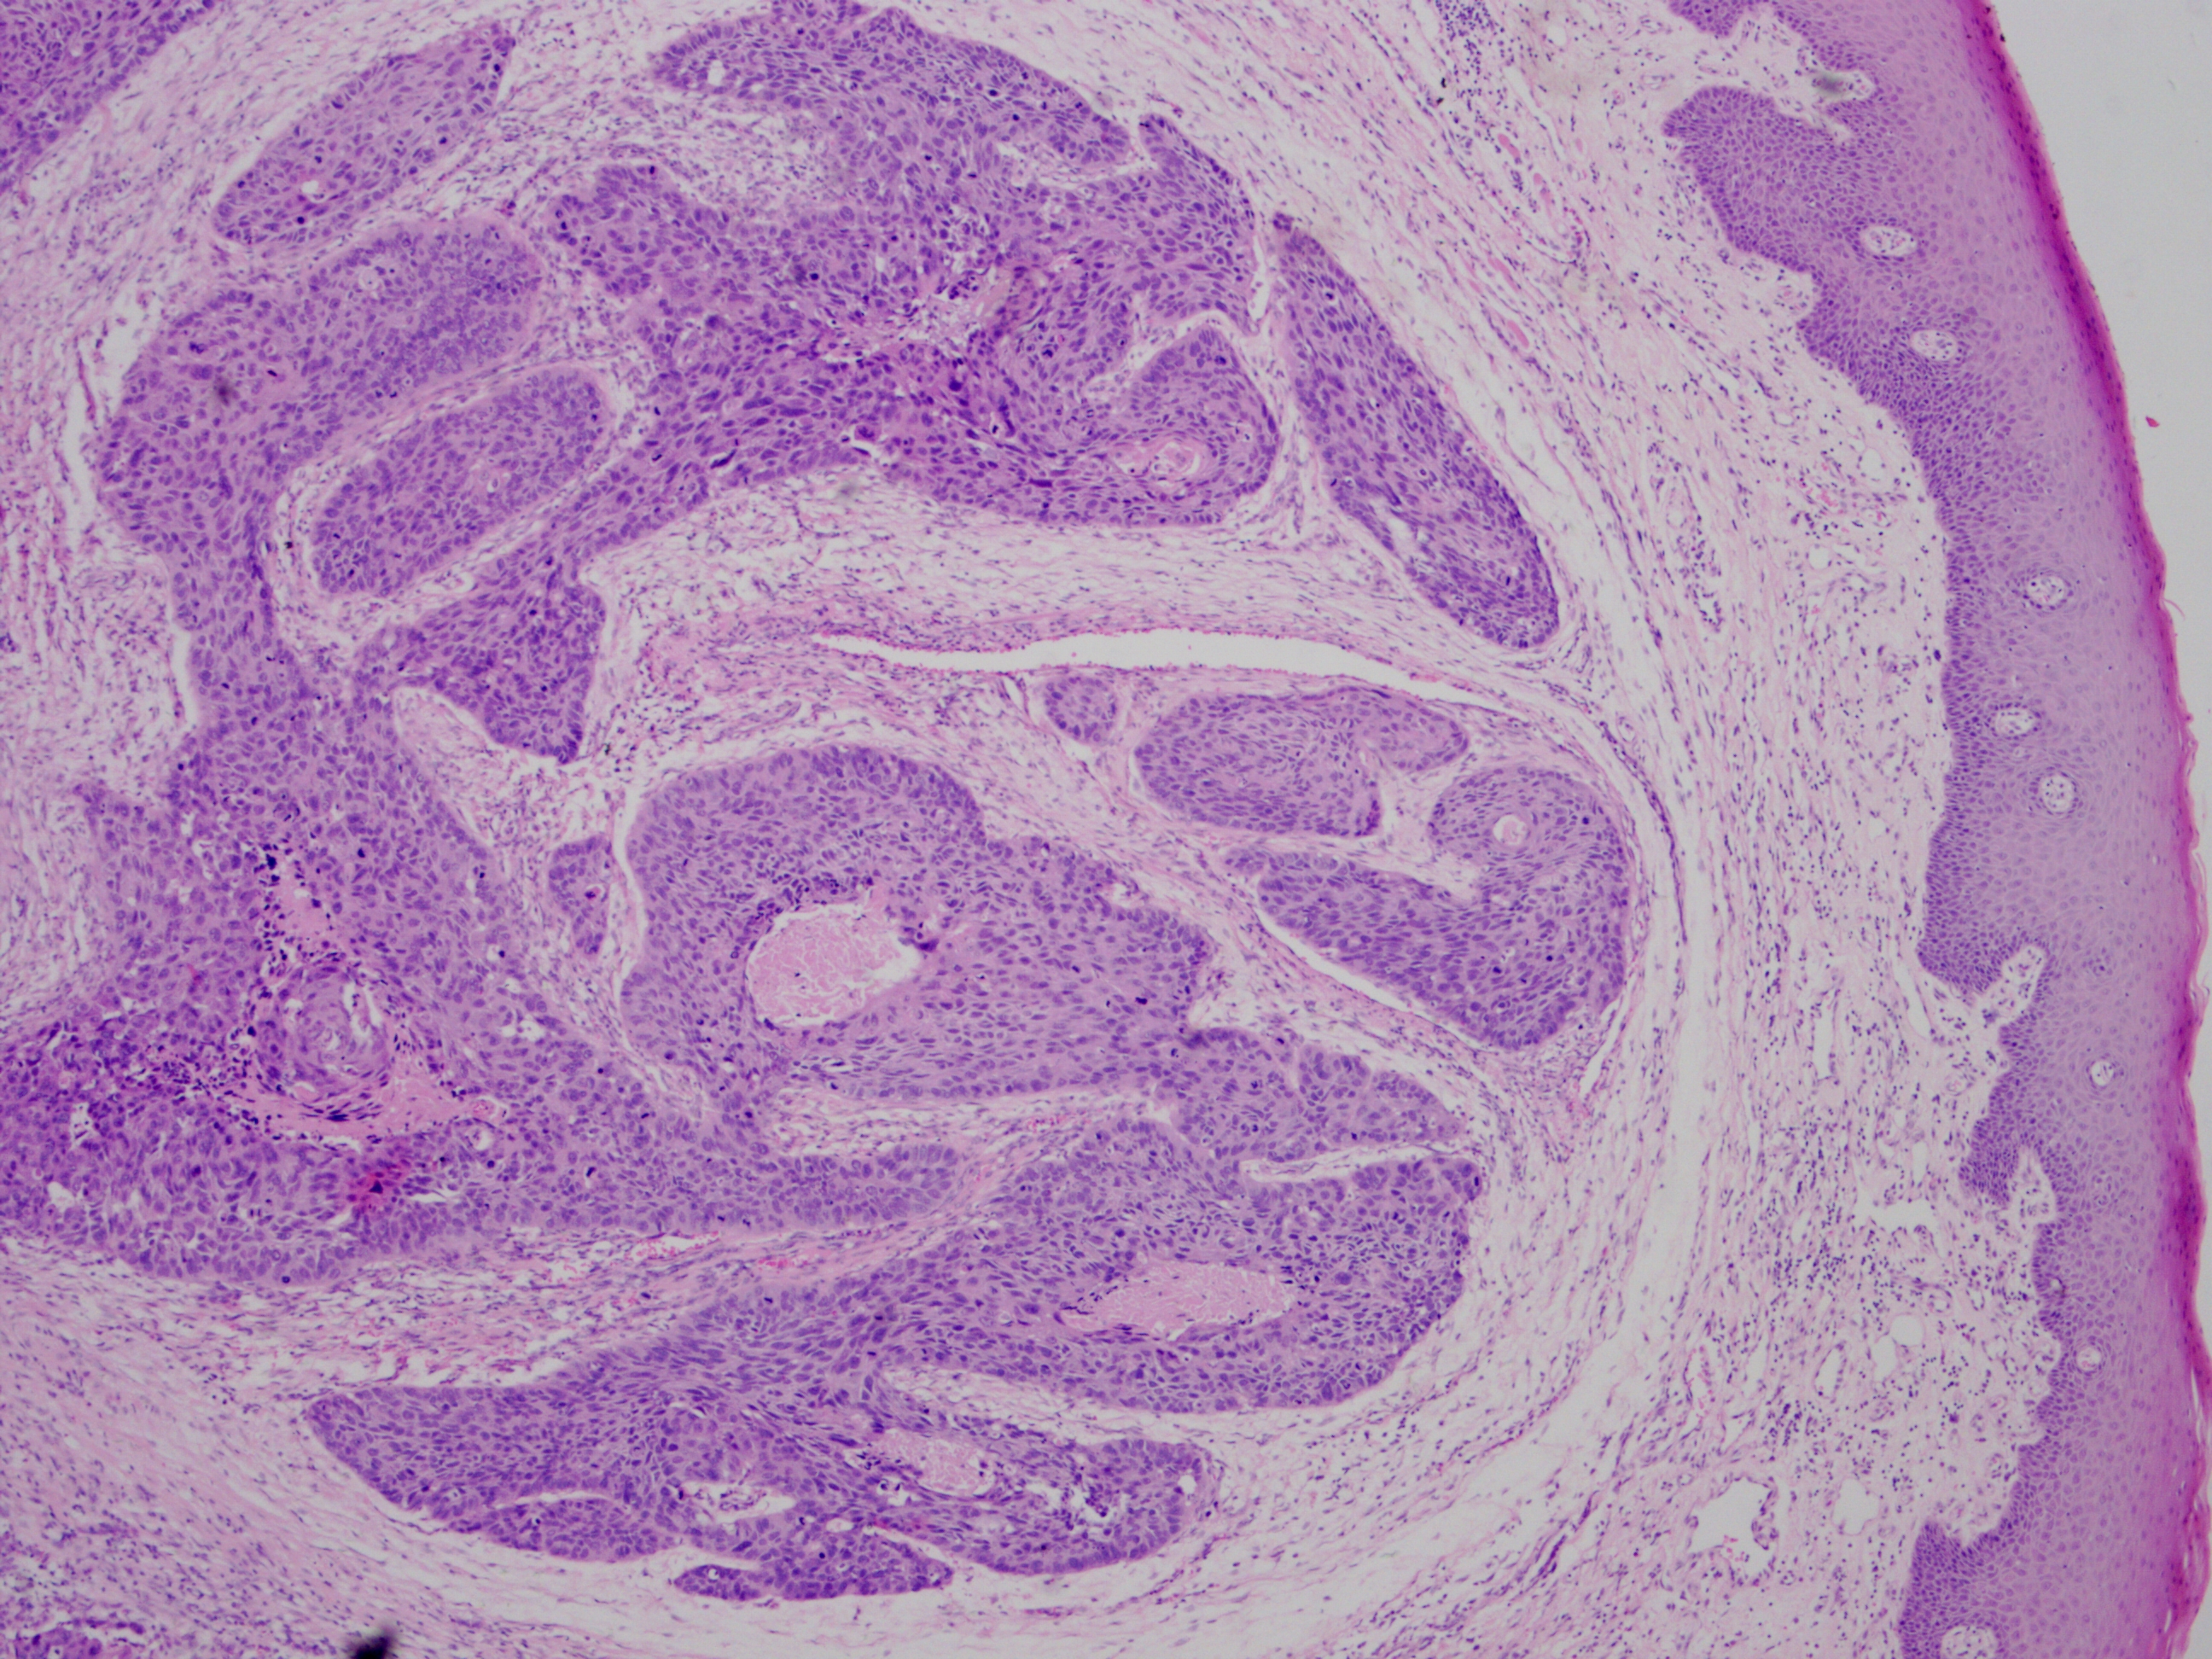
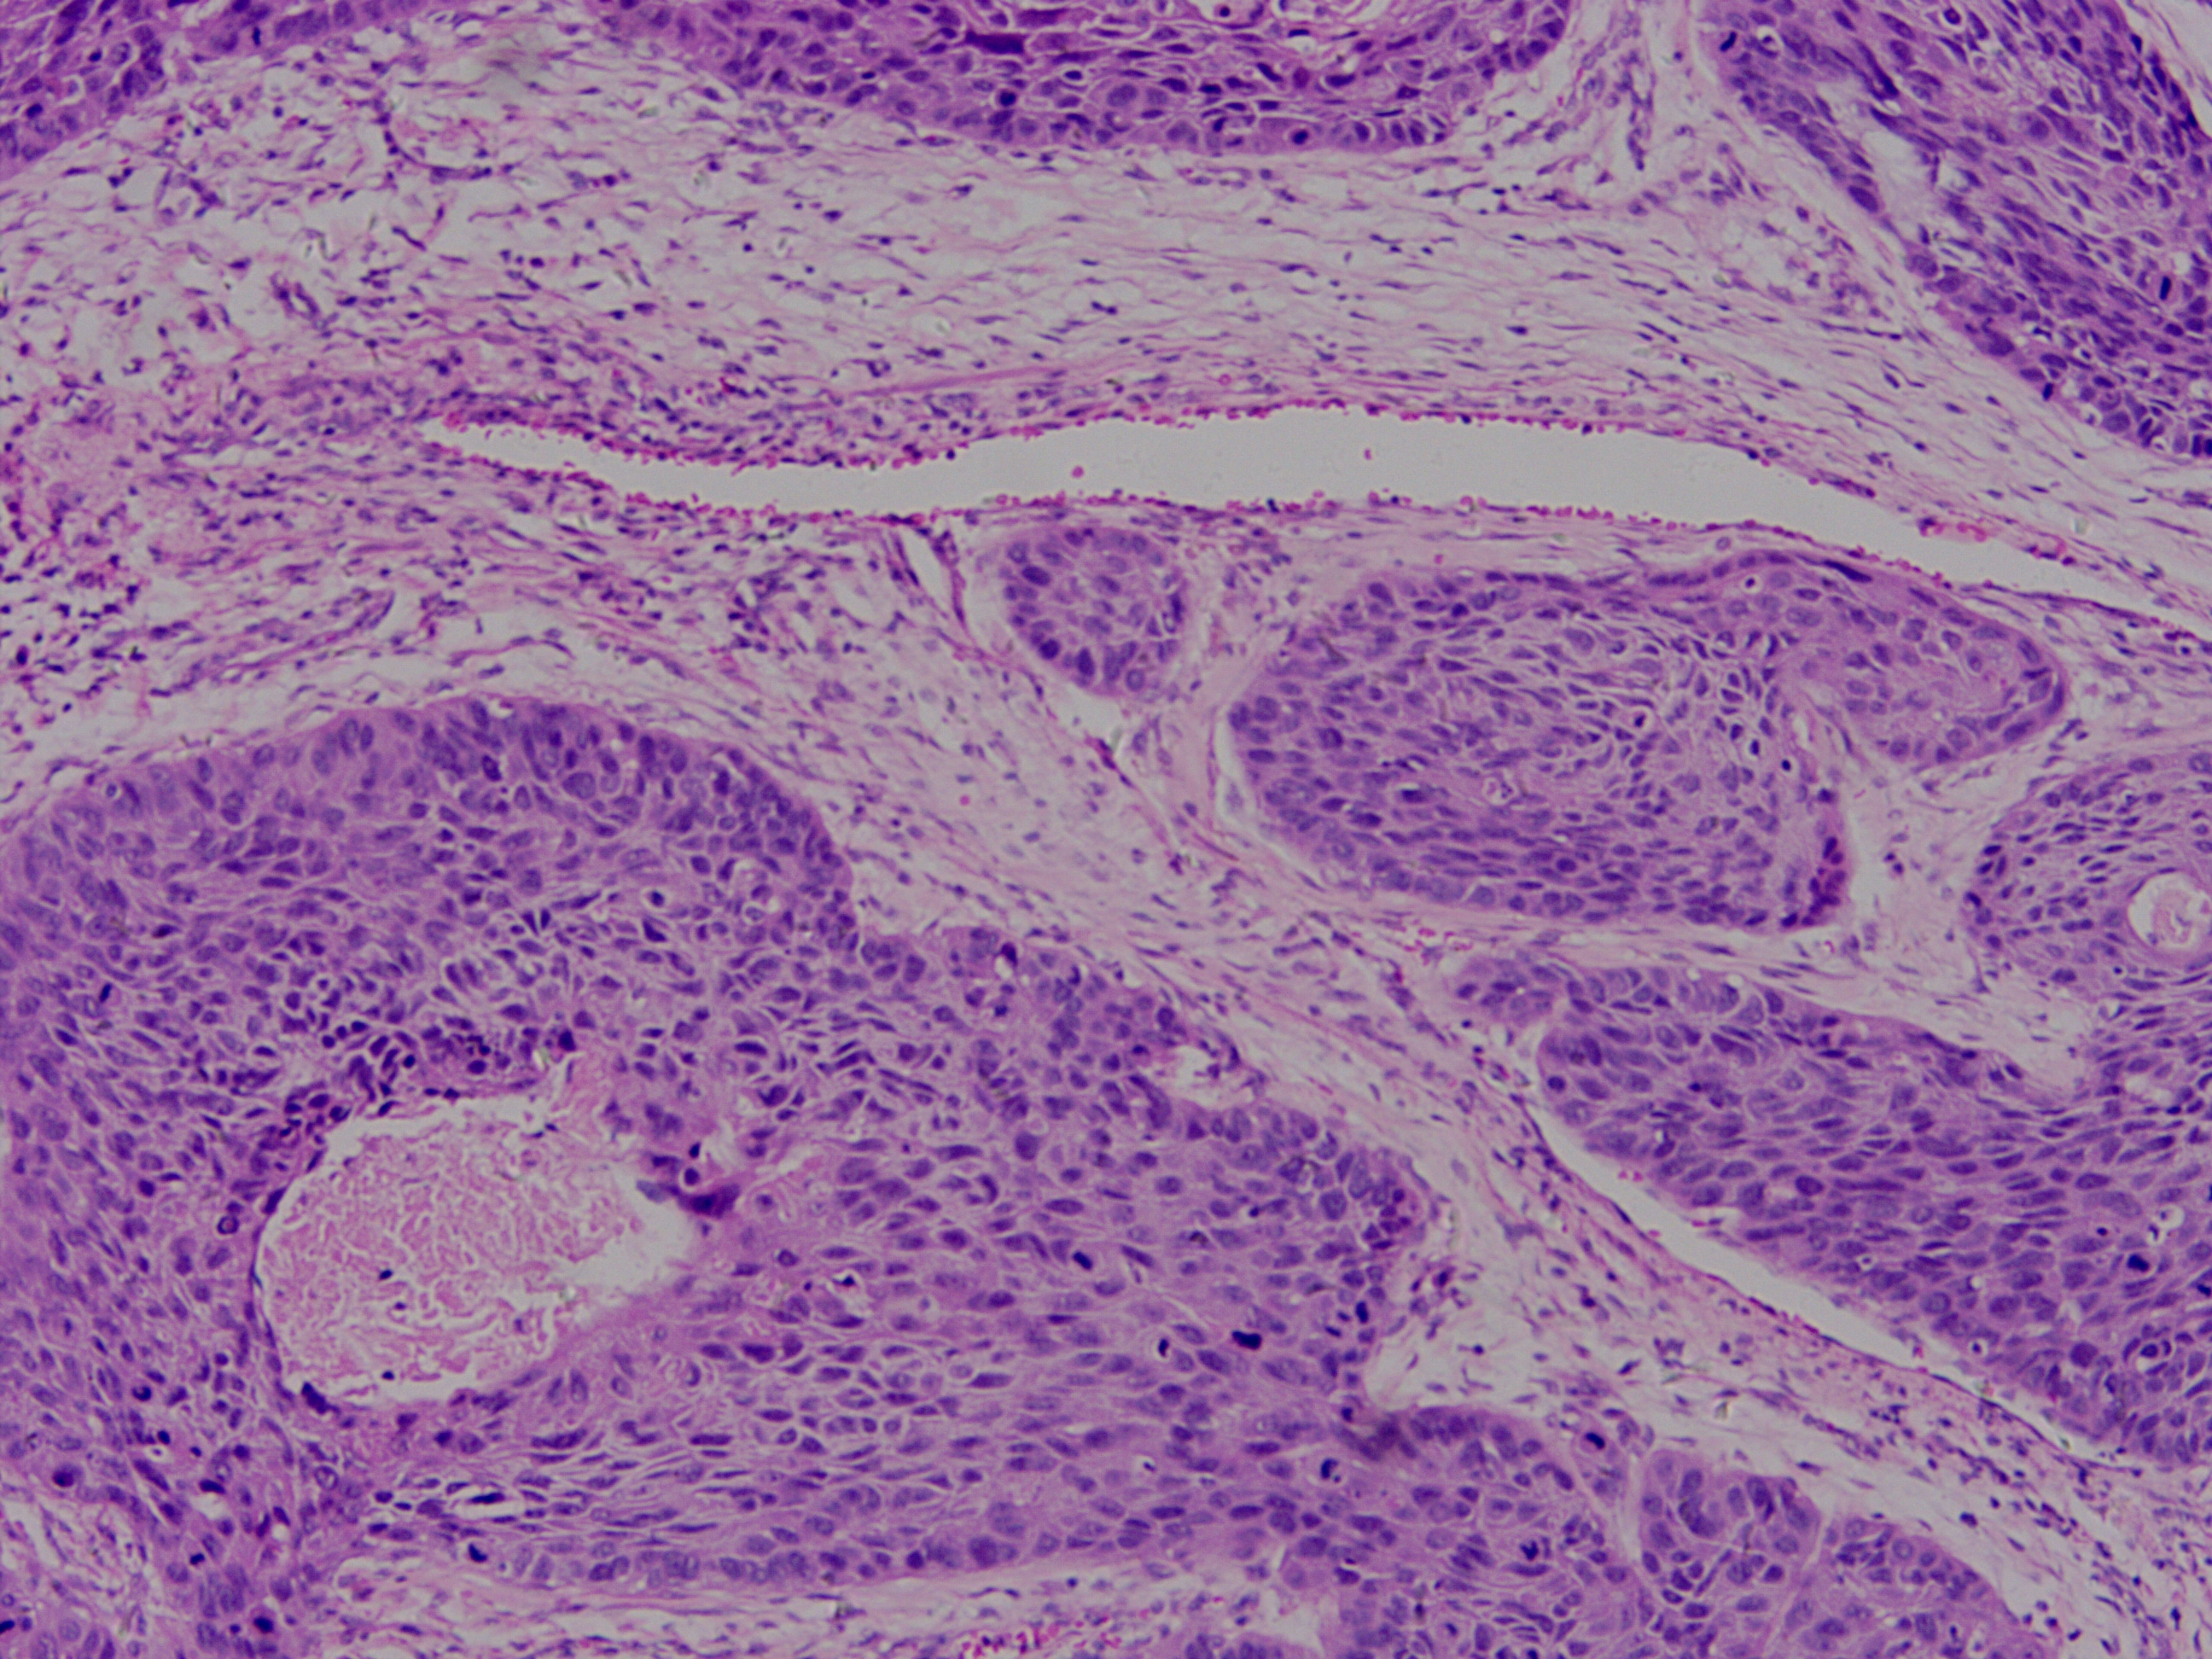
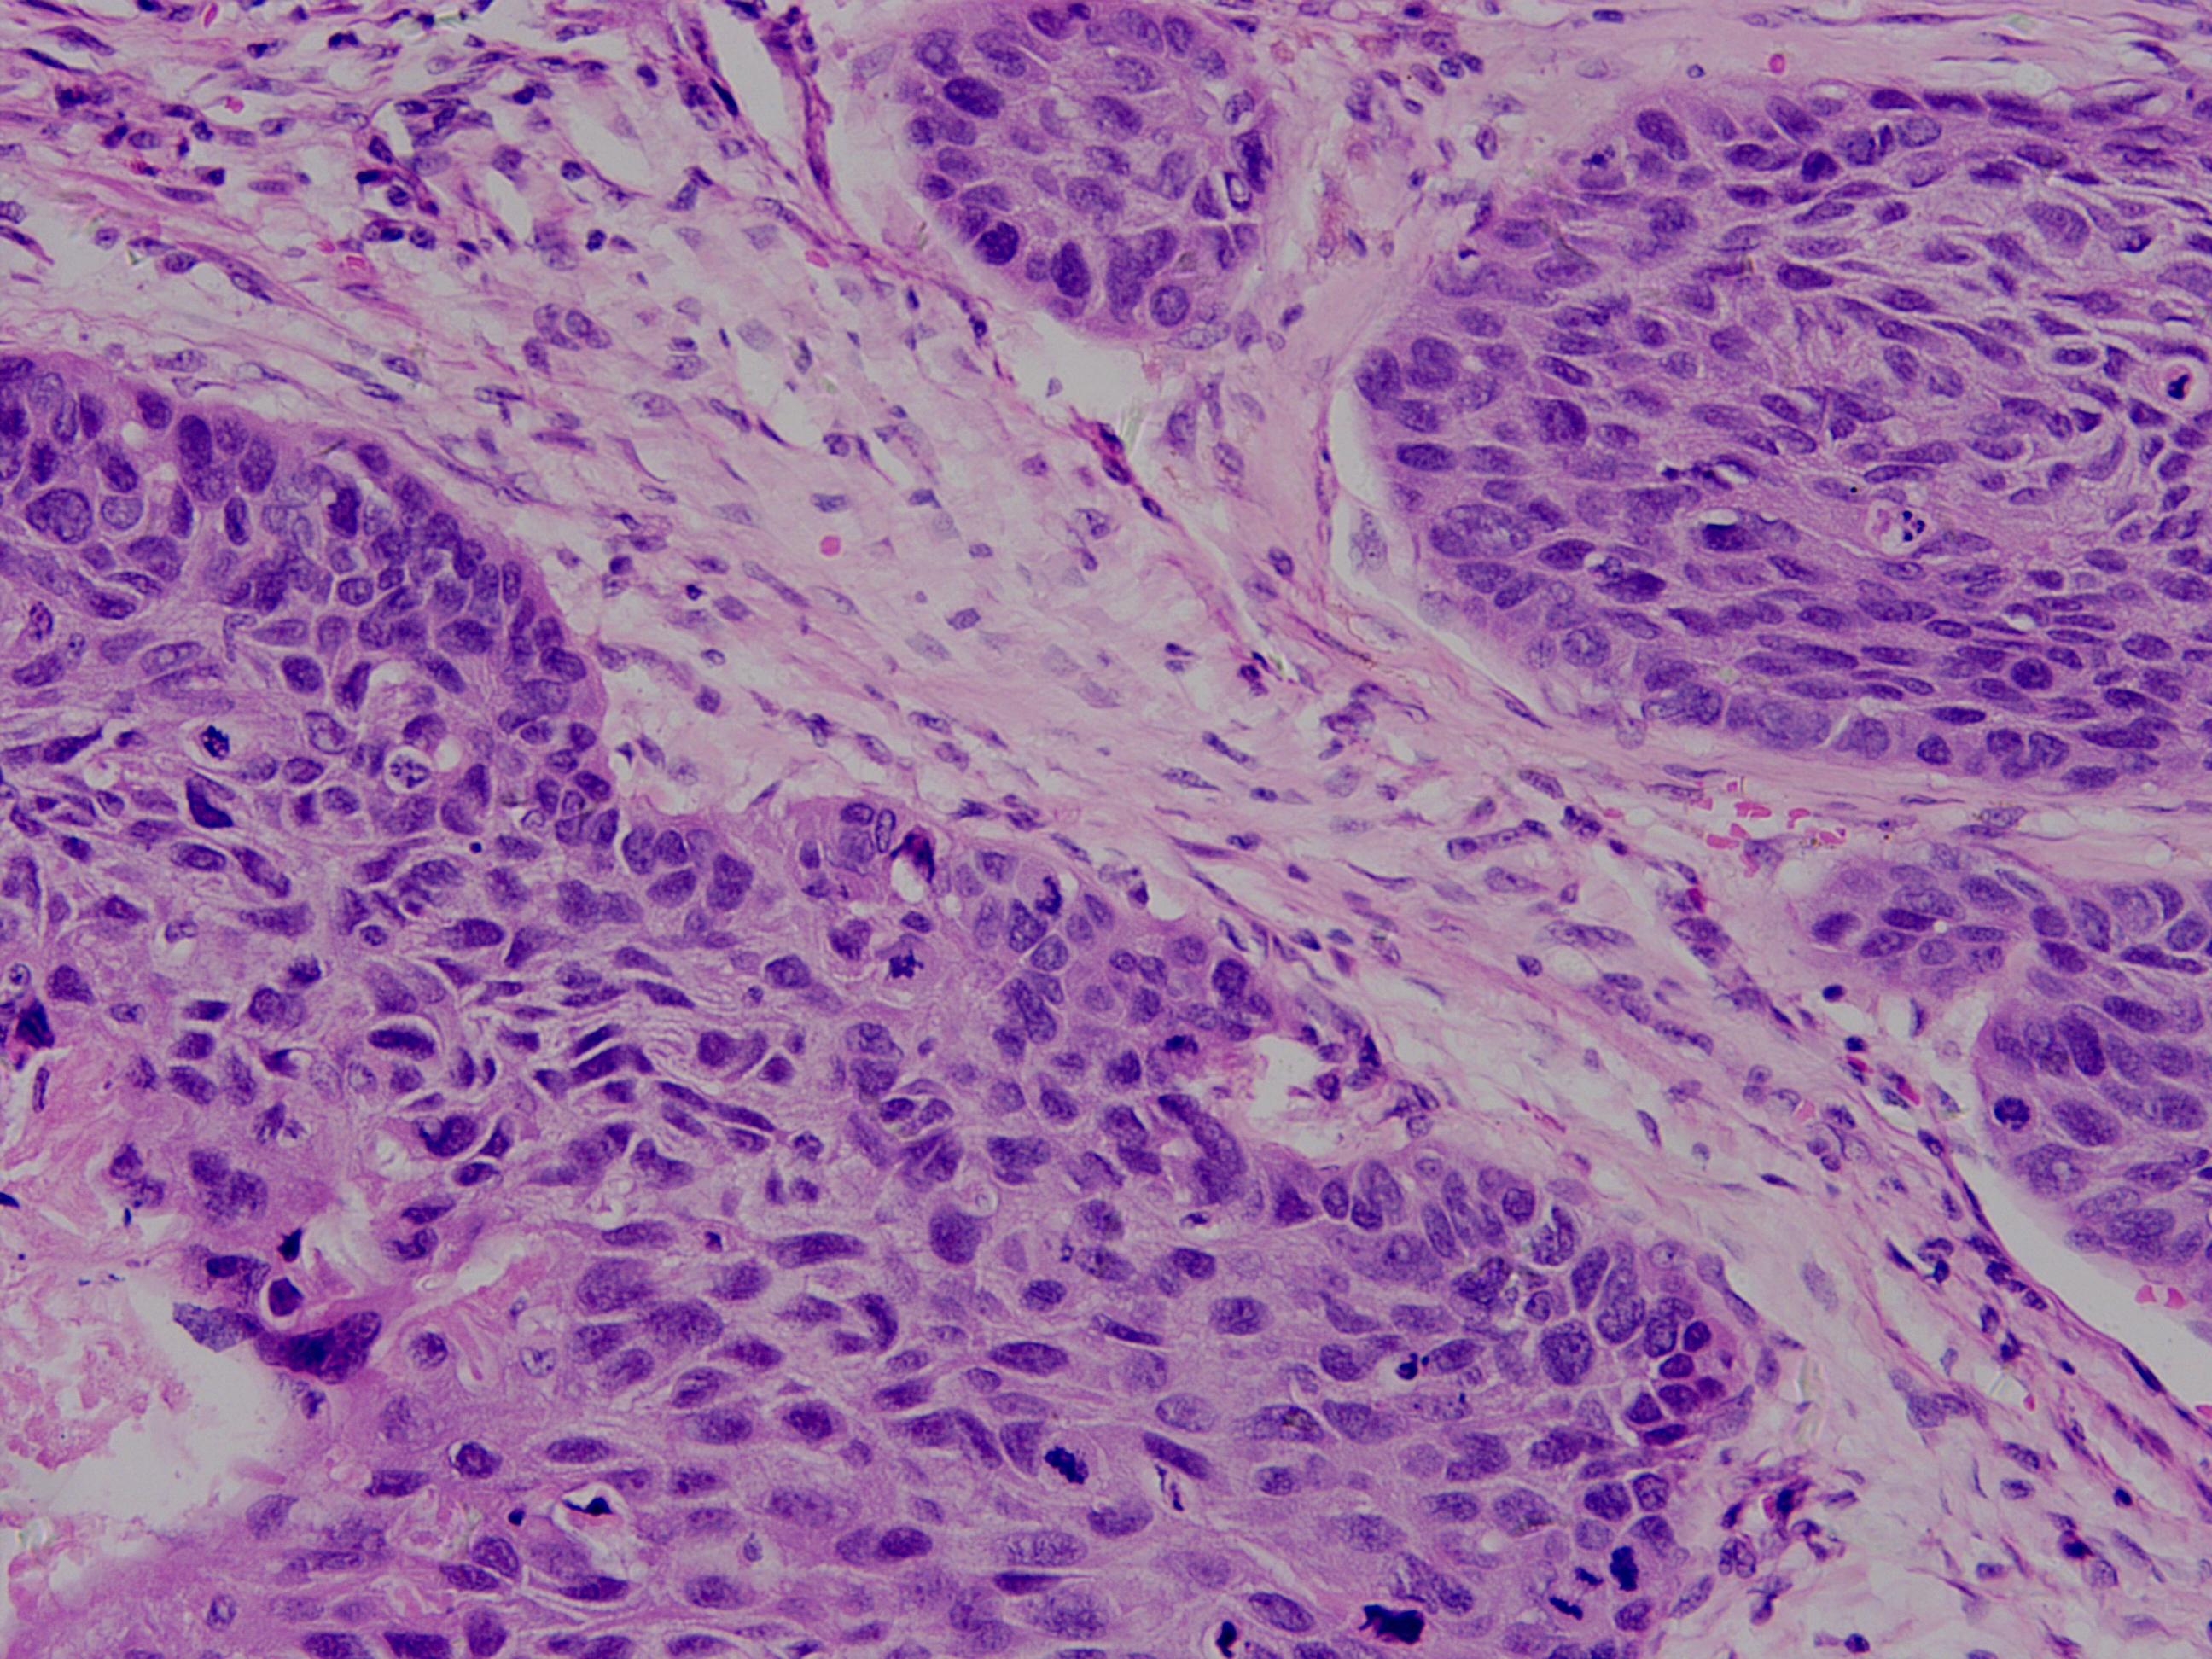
Light microscopy, hematoxylin and eosin stain, tissue from the tongue. In view is the tumor at ×40, ×100 and ×200, in that order.
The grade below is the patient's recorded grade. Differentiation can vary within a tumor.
The patient's tumor was reported as squamous cell carcinoma (SCC), poorly differentiated.